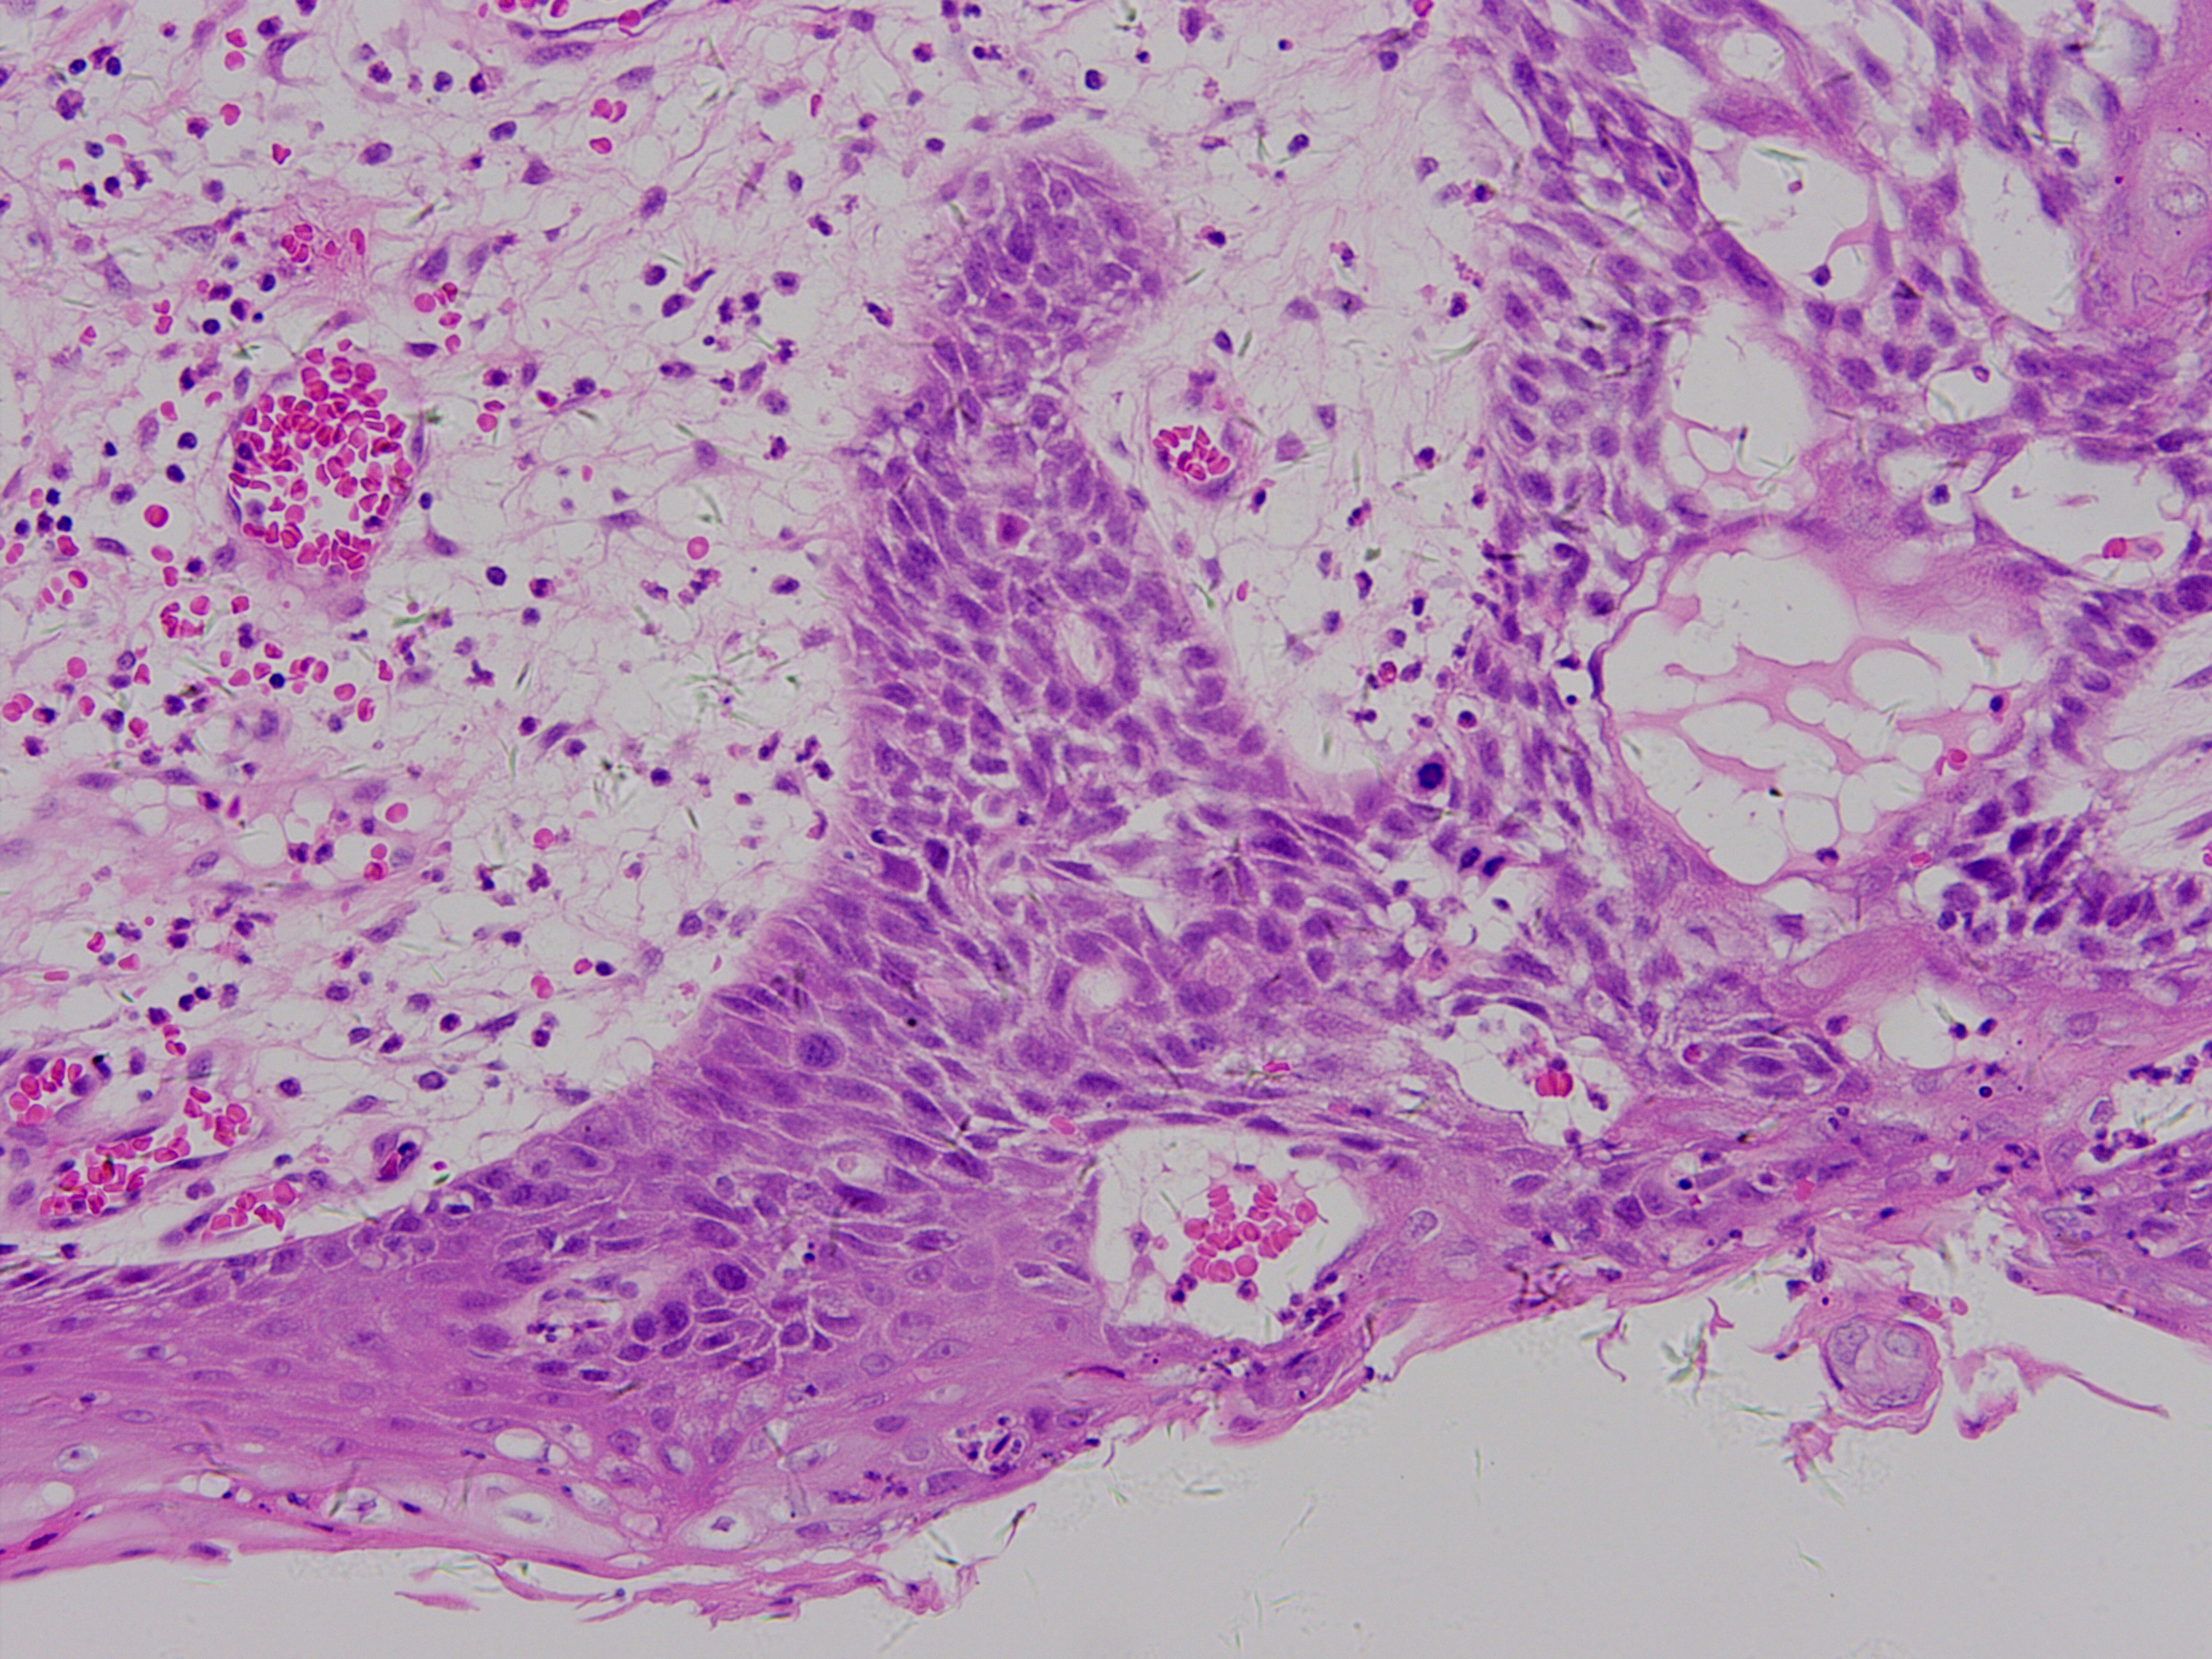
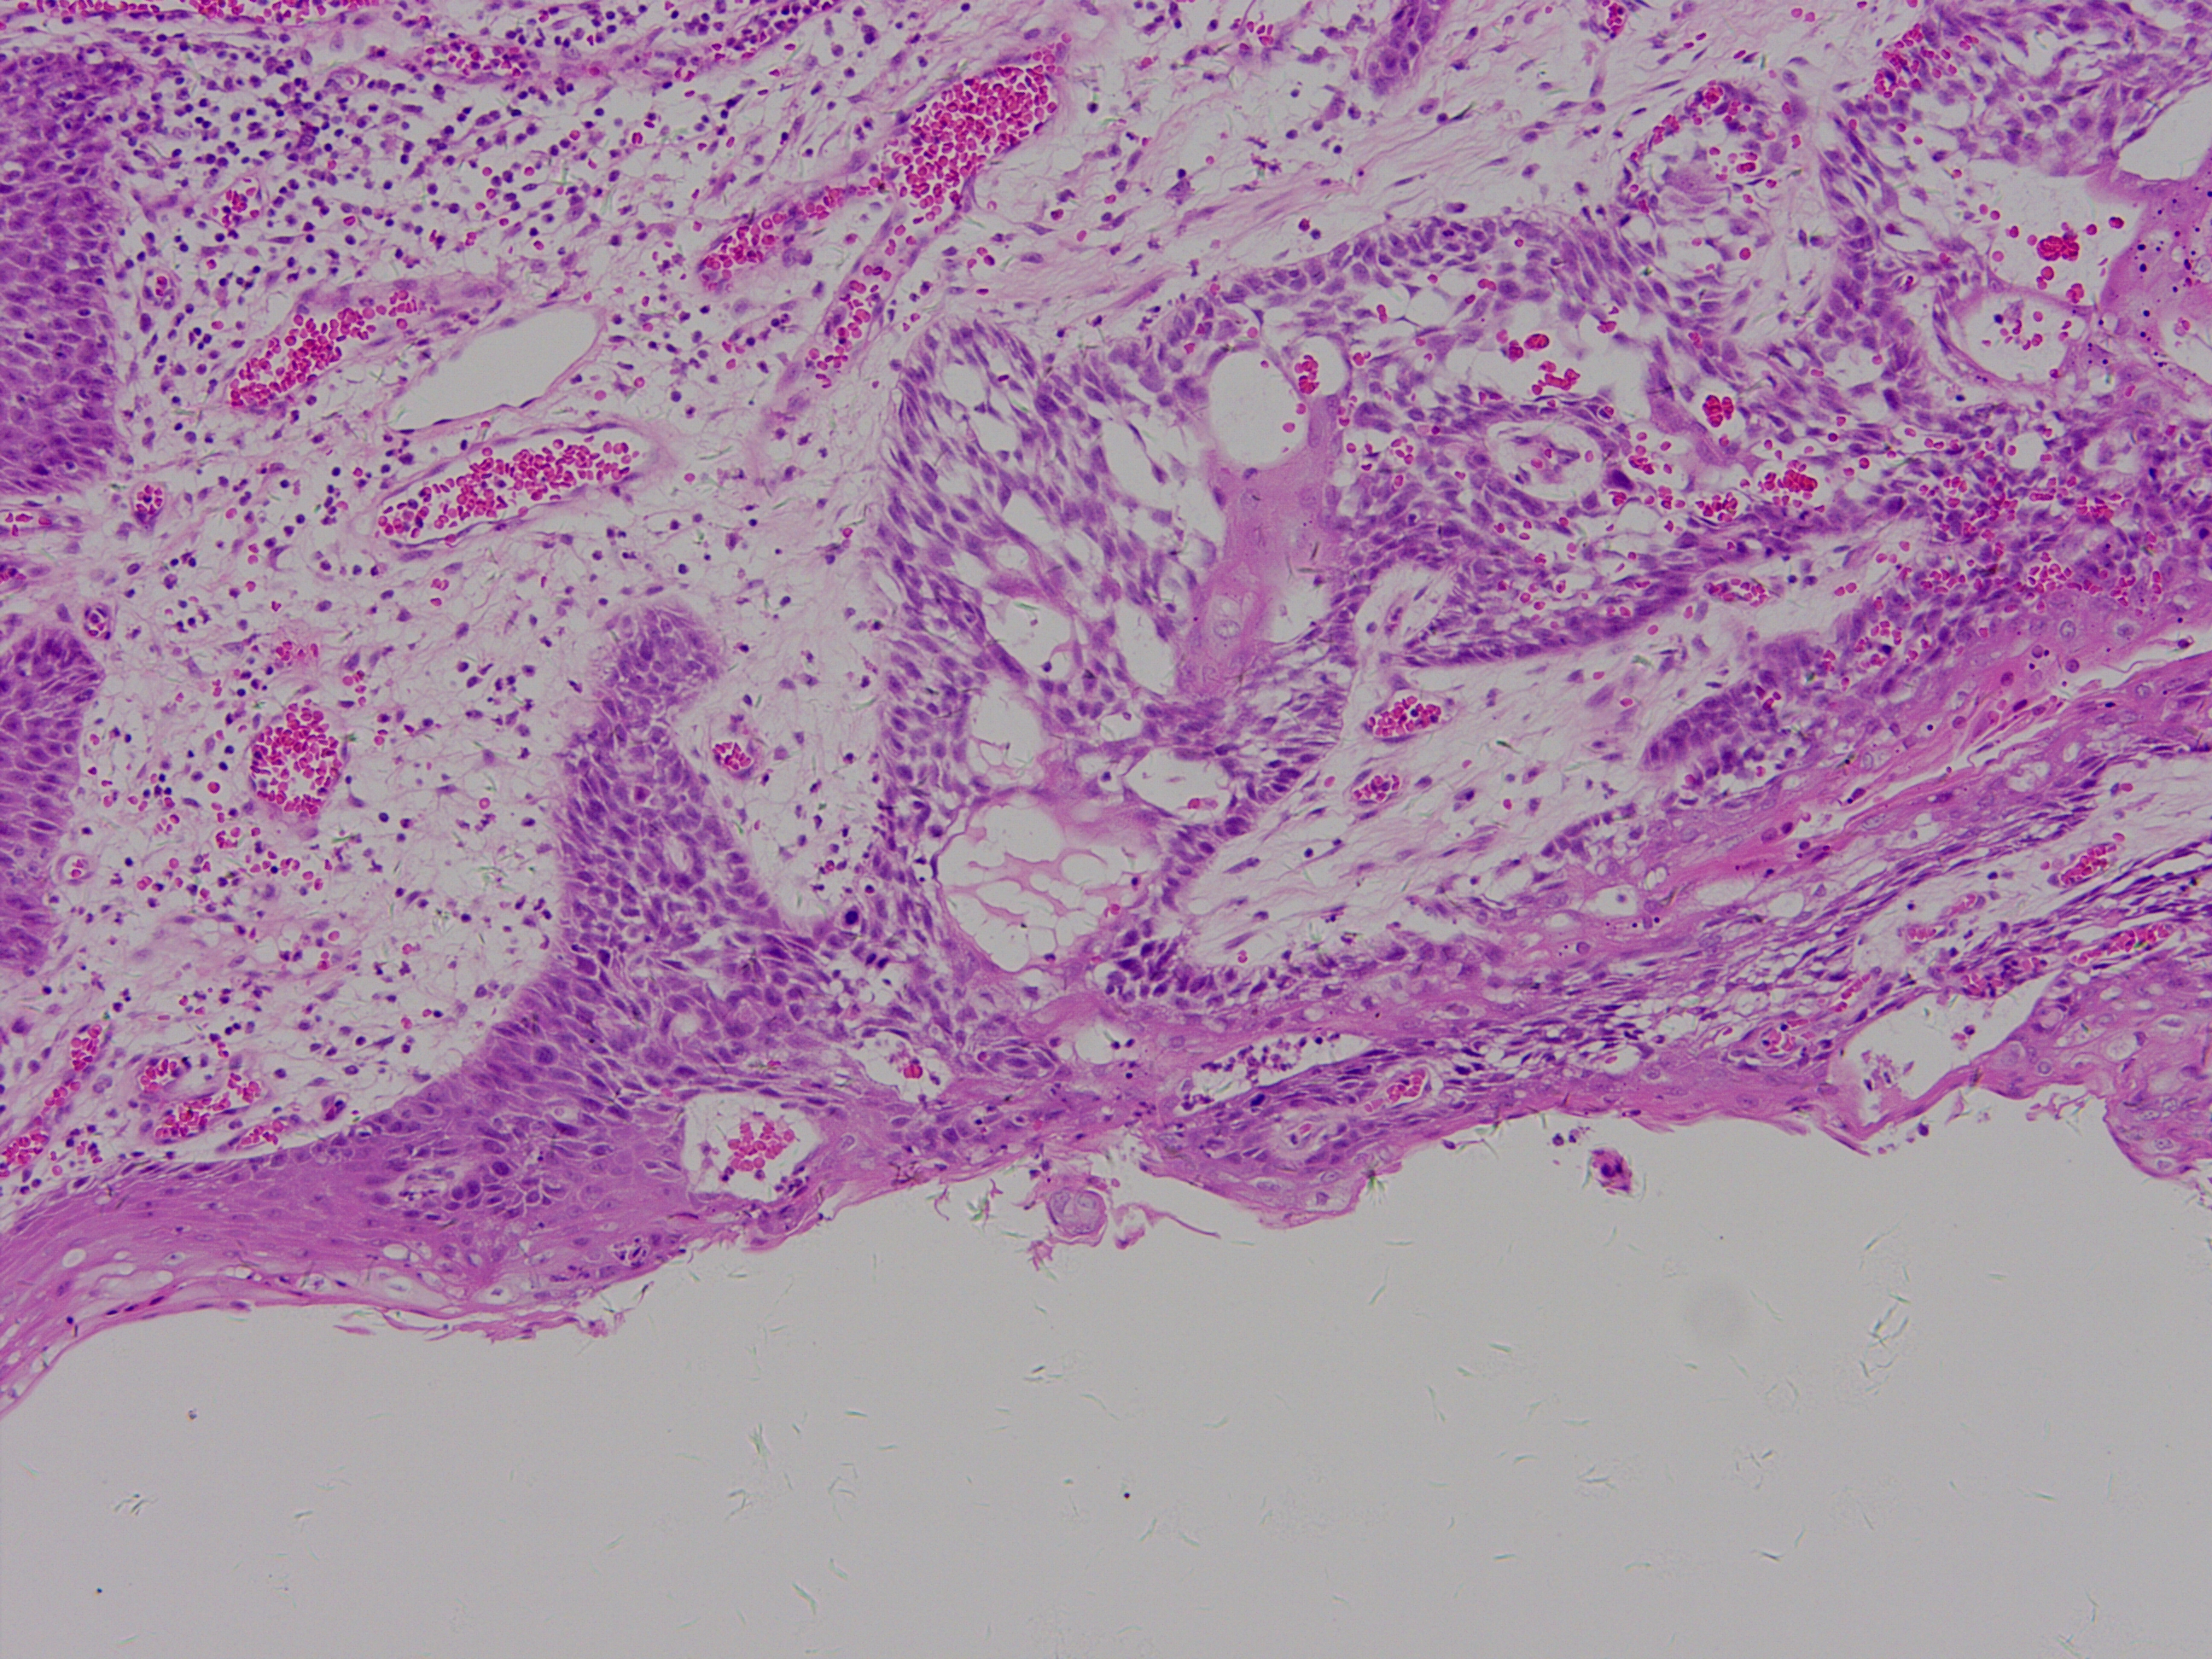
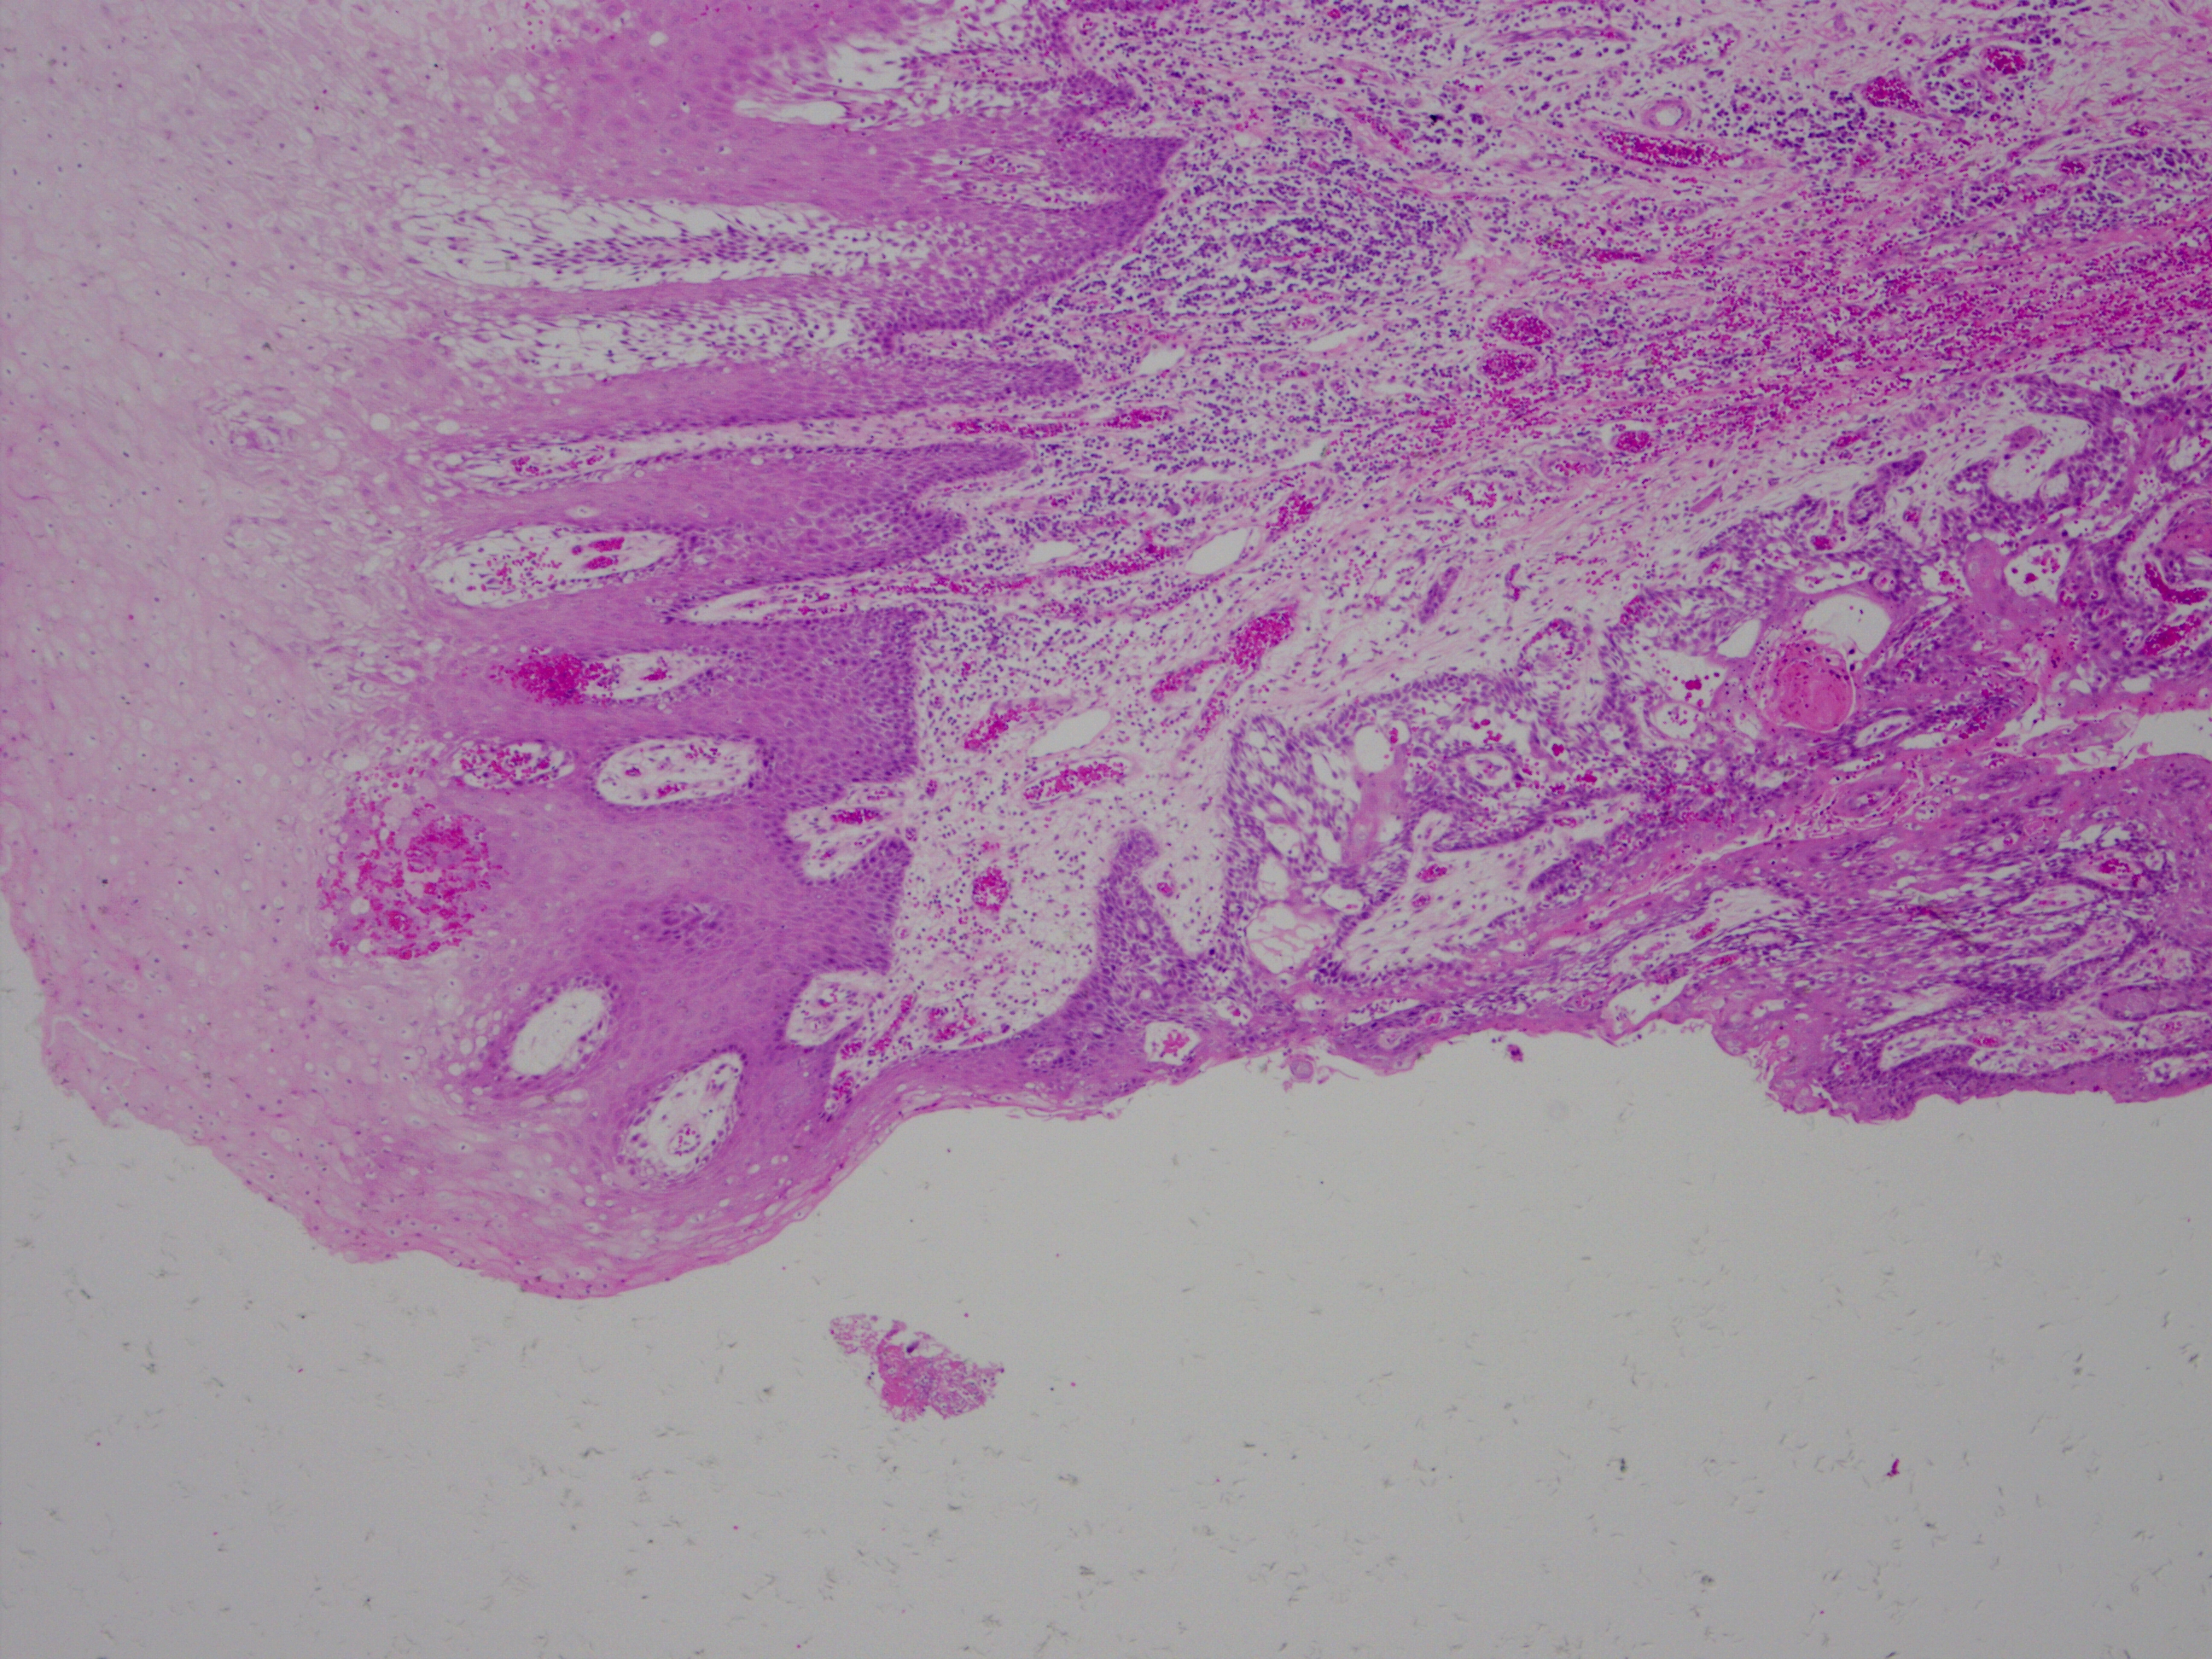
Histology of a lesion of the gingiva or jaw (H&E). The pathologist photographed the tumor at ×200, ×100 and ×40, in that order.
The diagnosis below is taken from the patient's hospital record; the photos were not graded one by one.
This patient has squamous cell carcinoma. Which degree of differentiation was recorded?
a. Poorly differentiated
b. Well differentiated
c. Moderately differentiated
Moderately differentiated (option c).